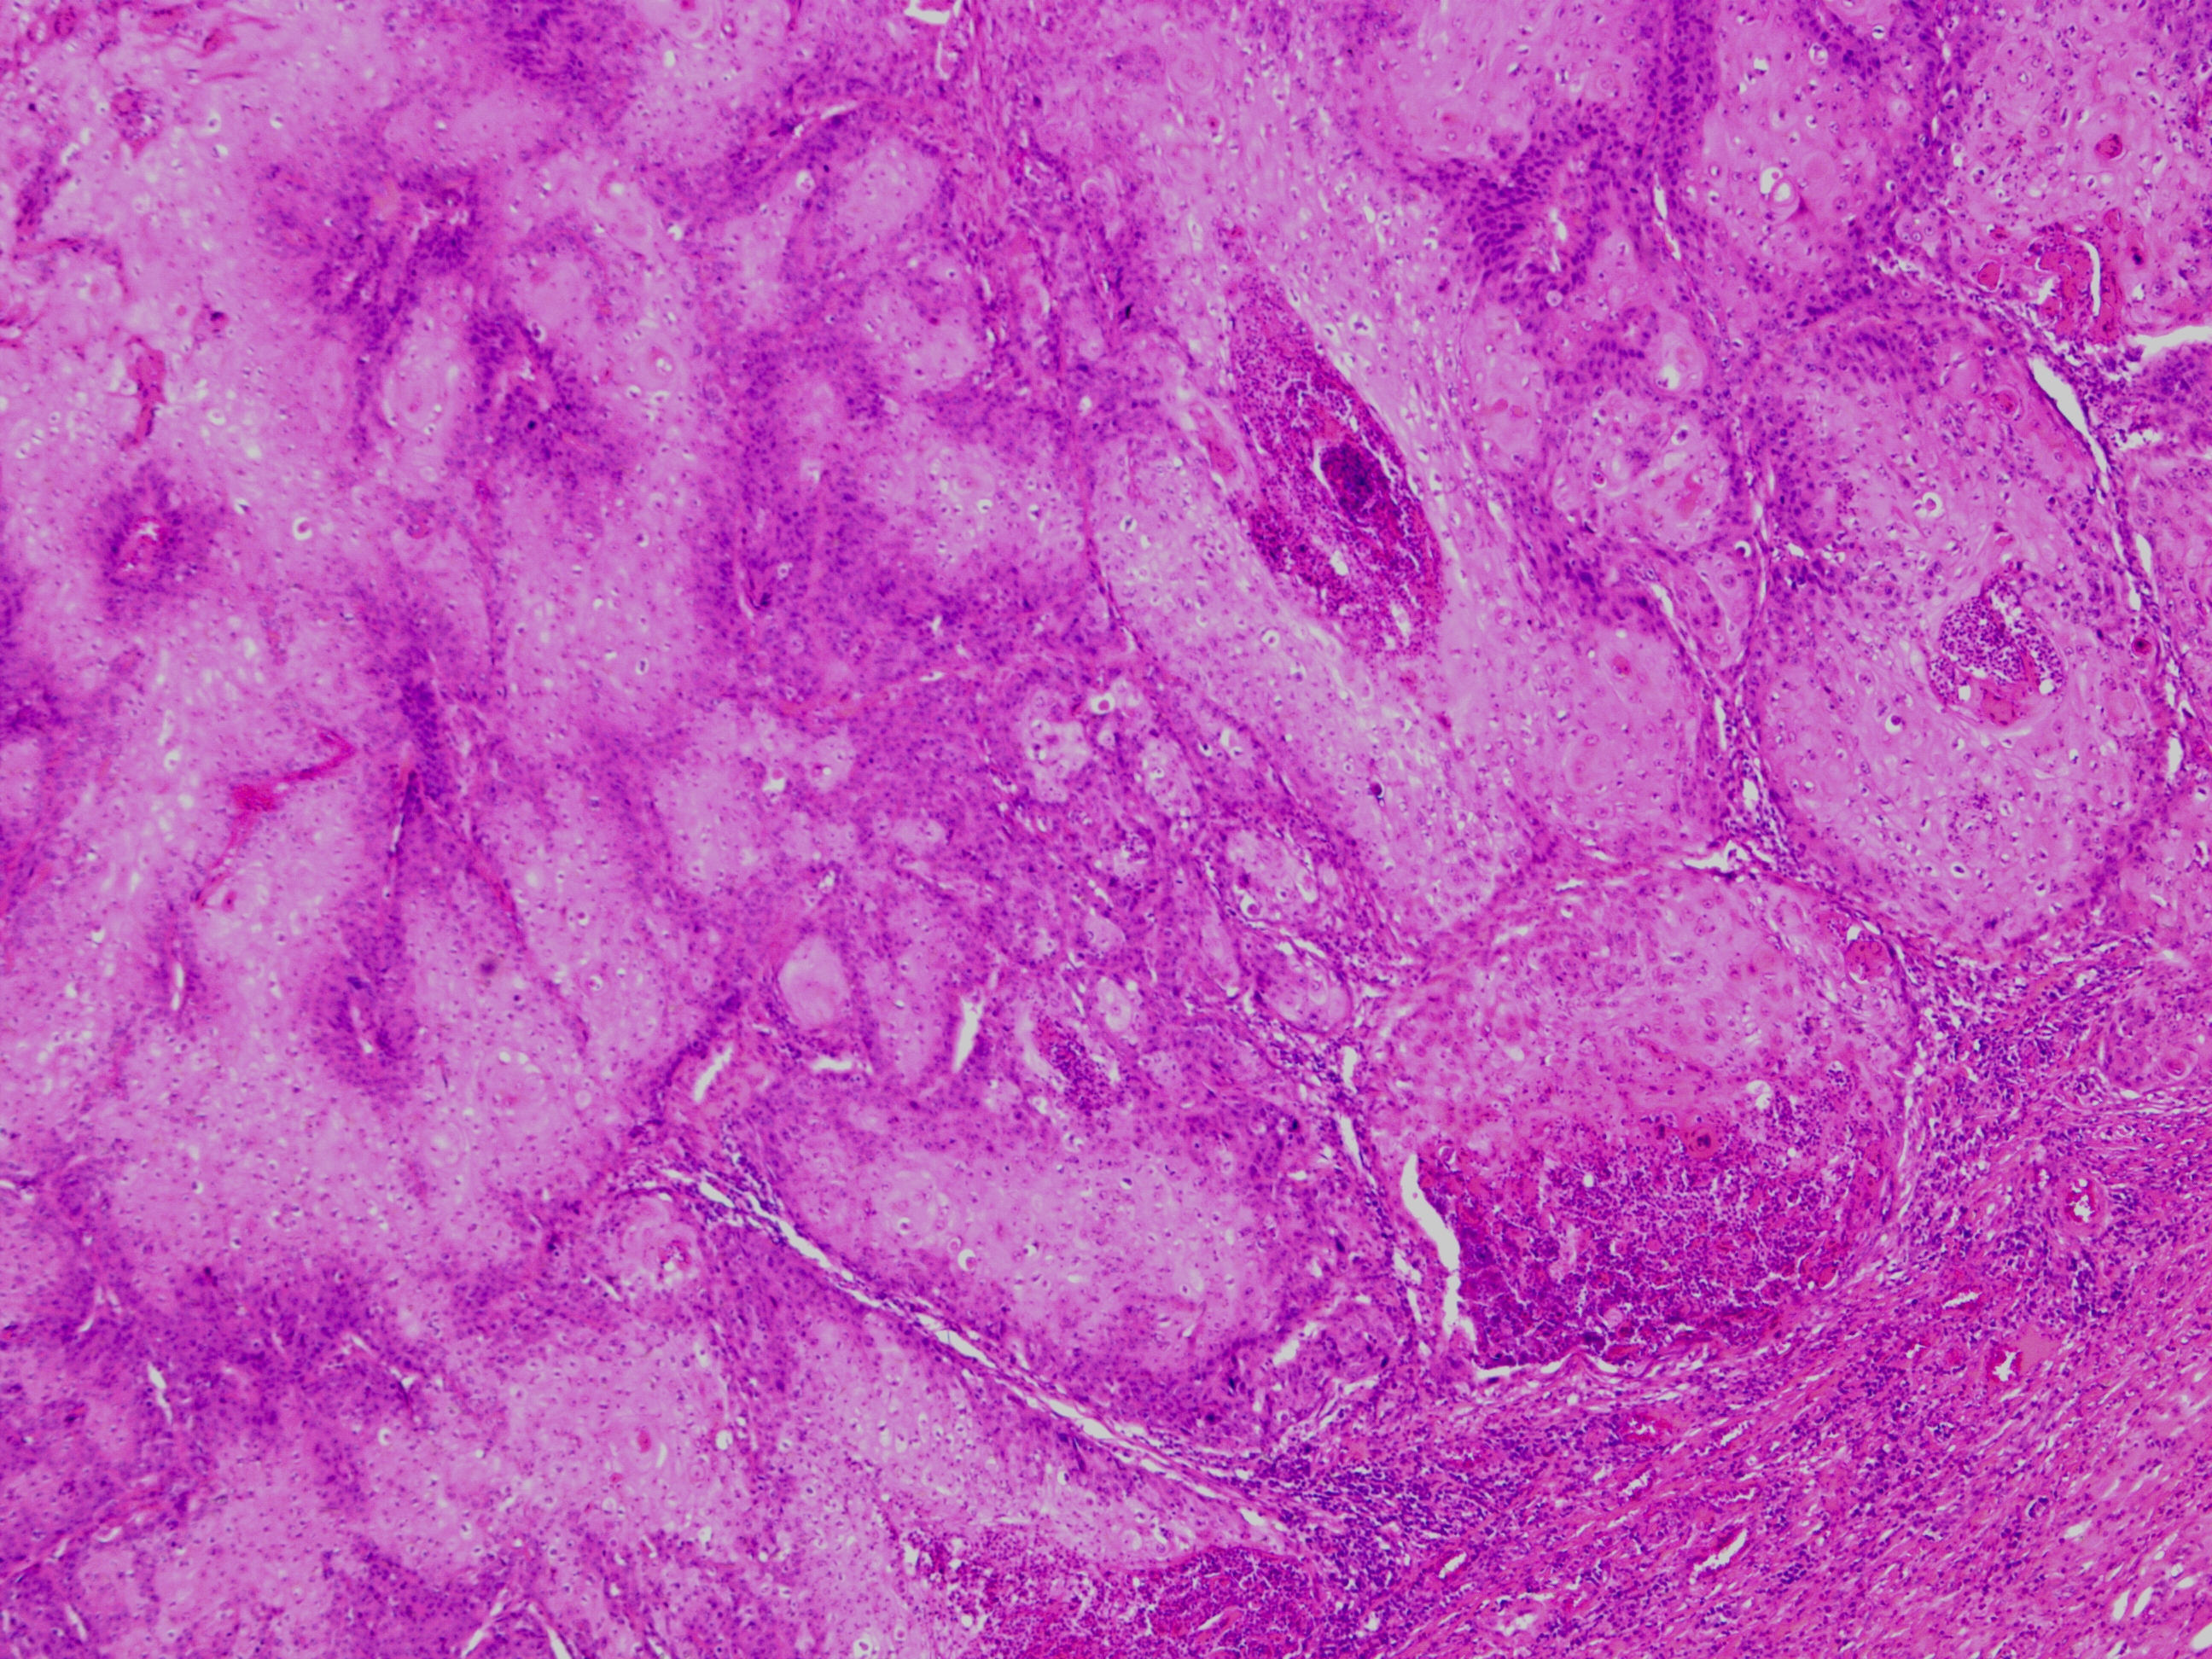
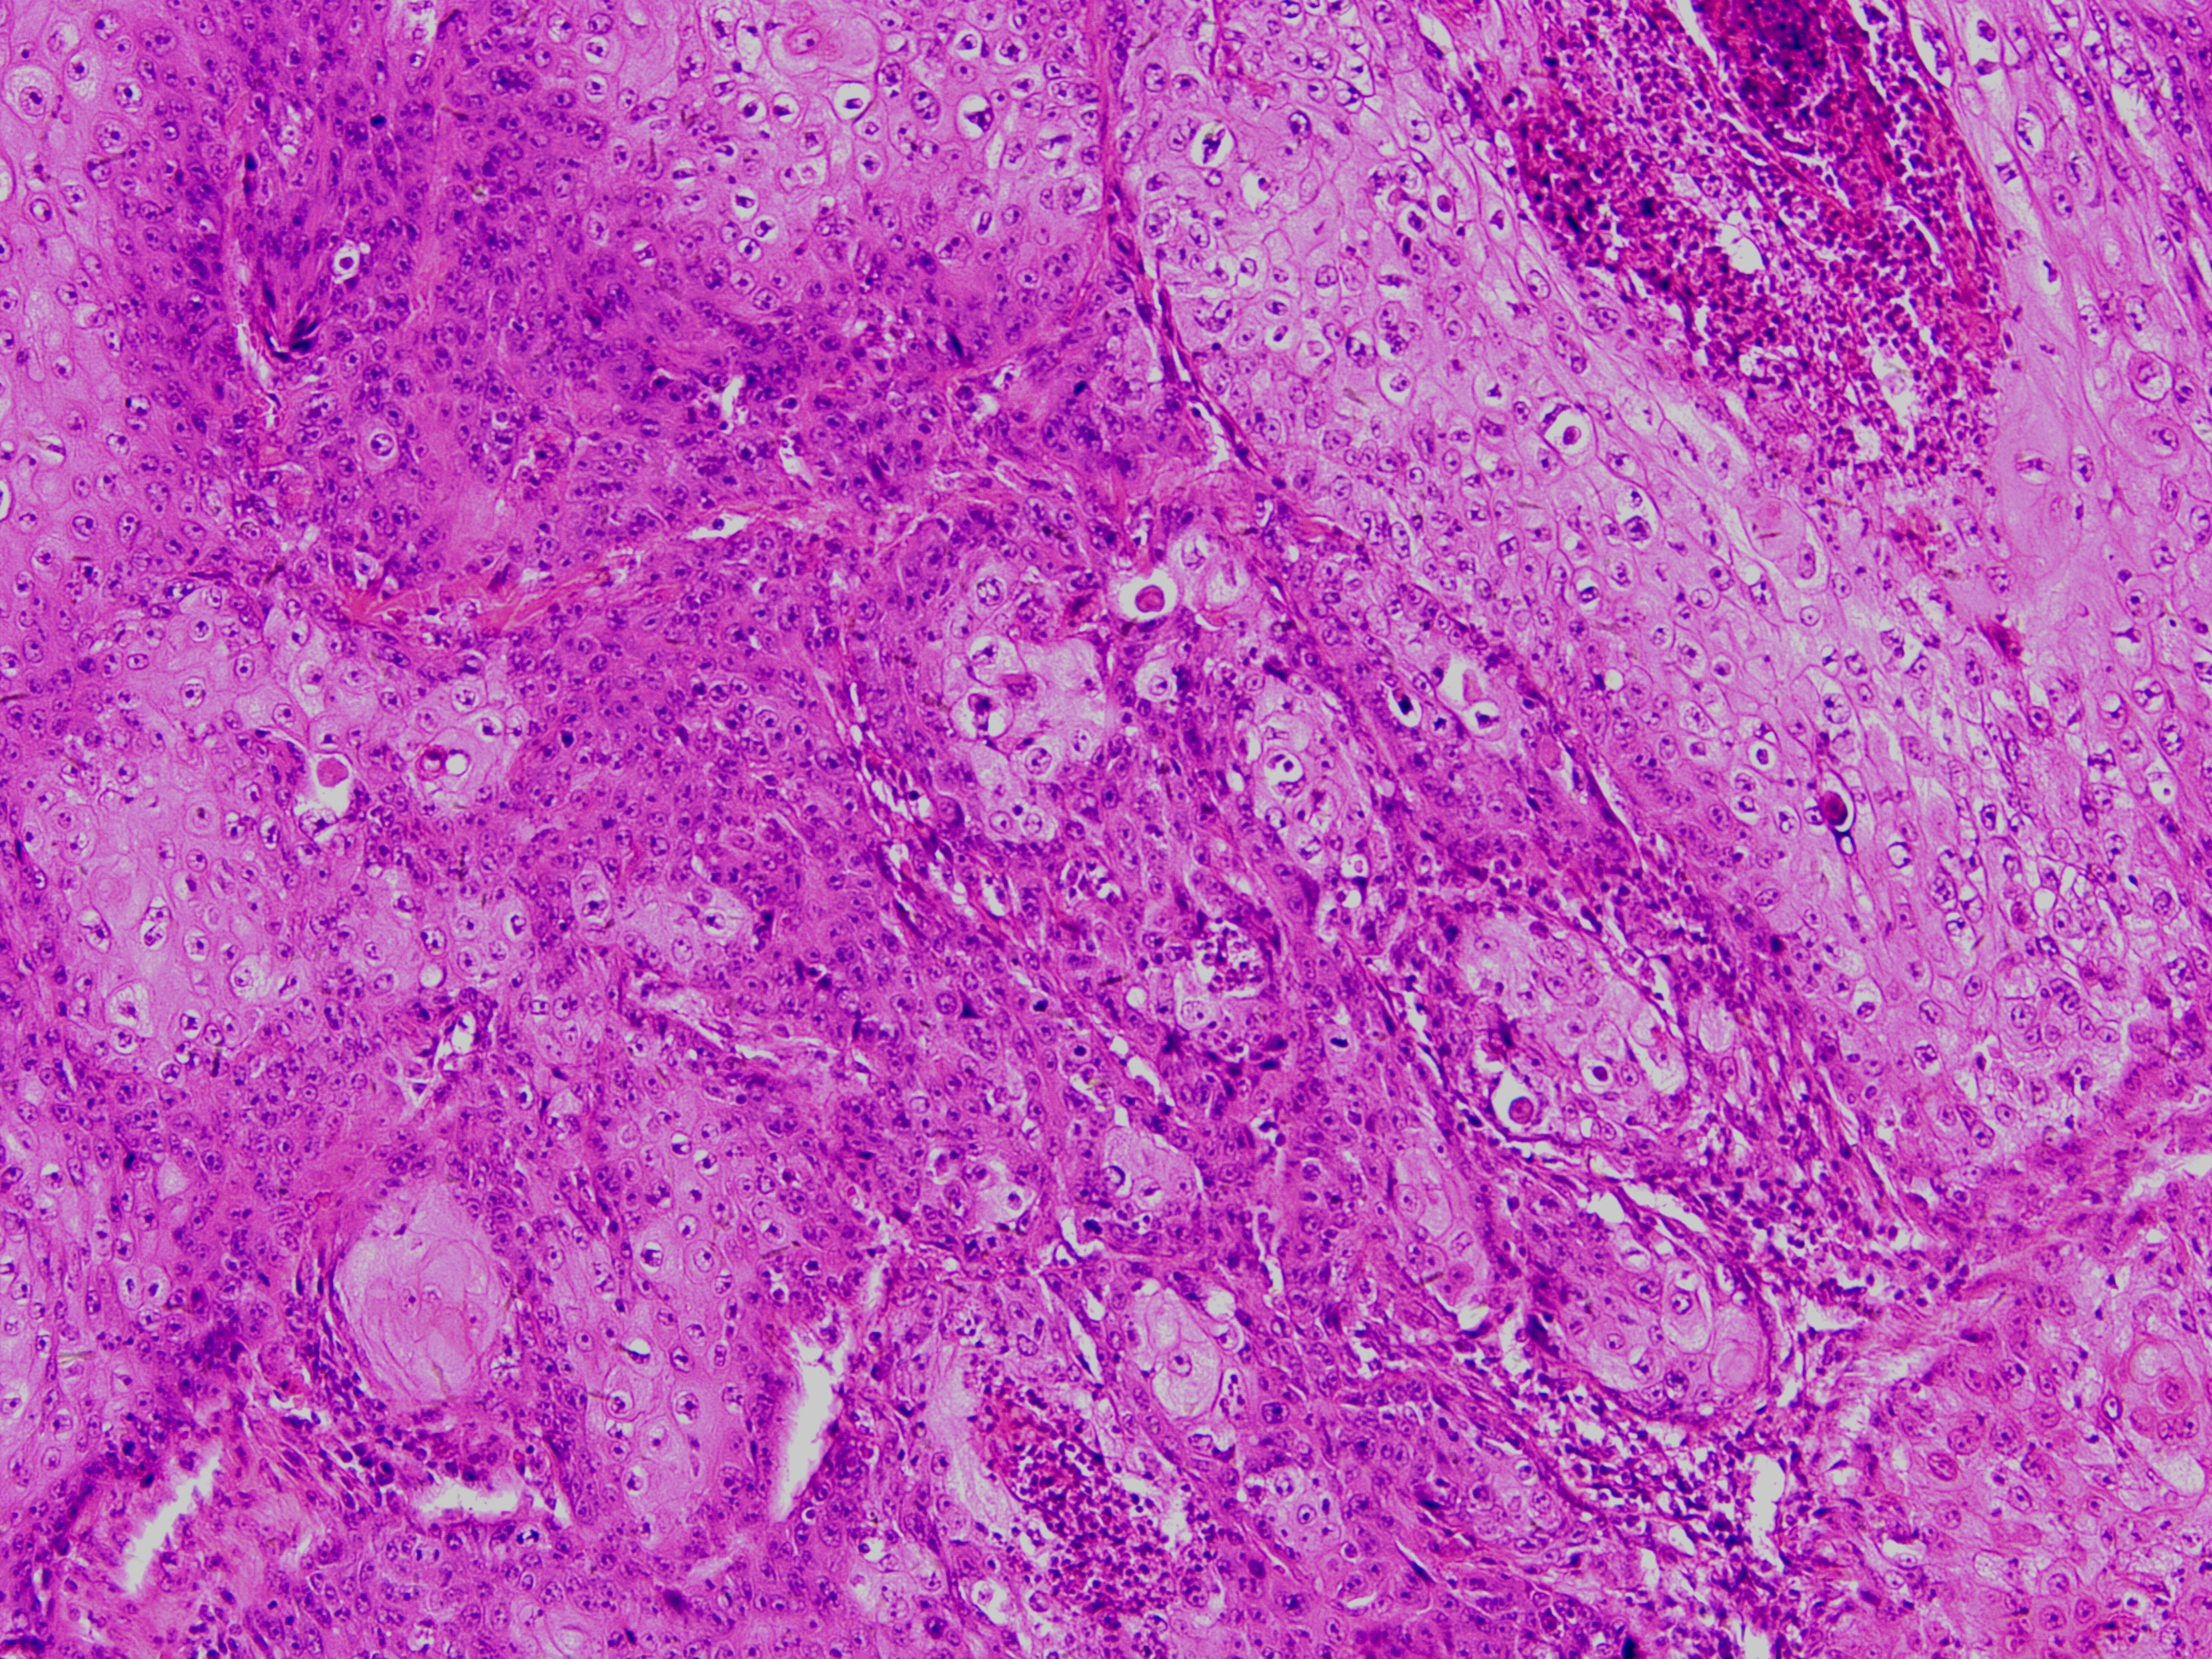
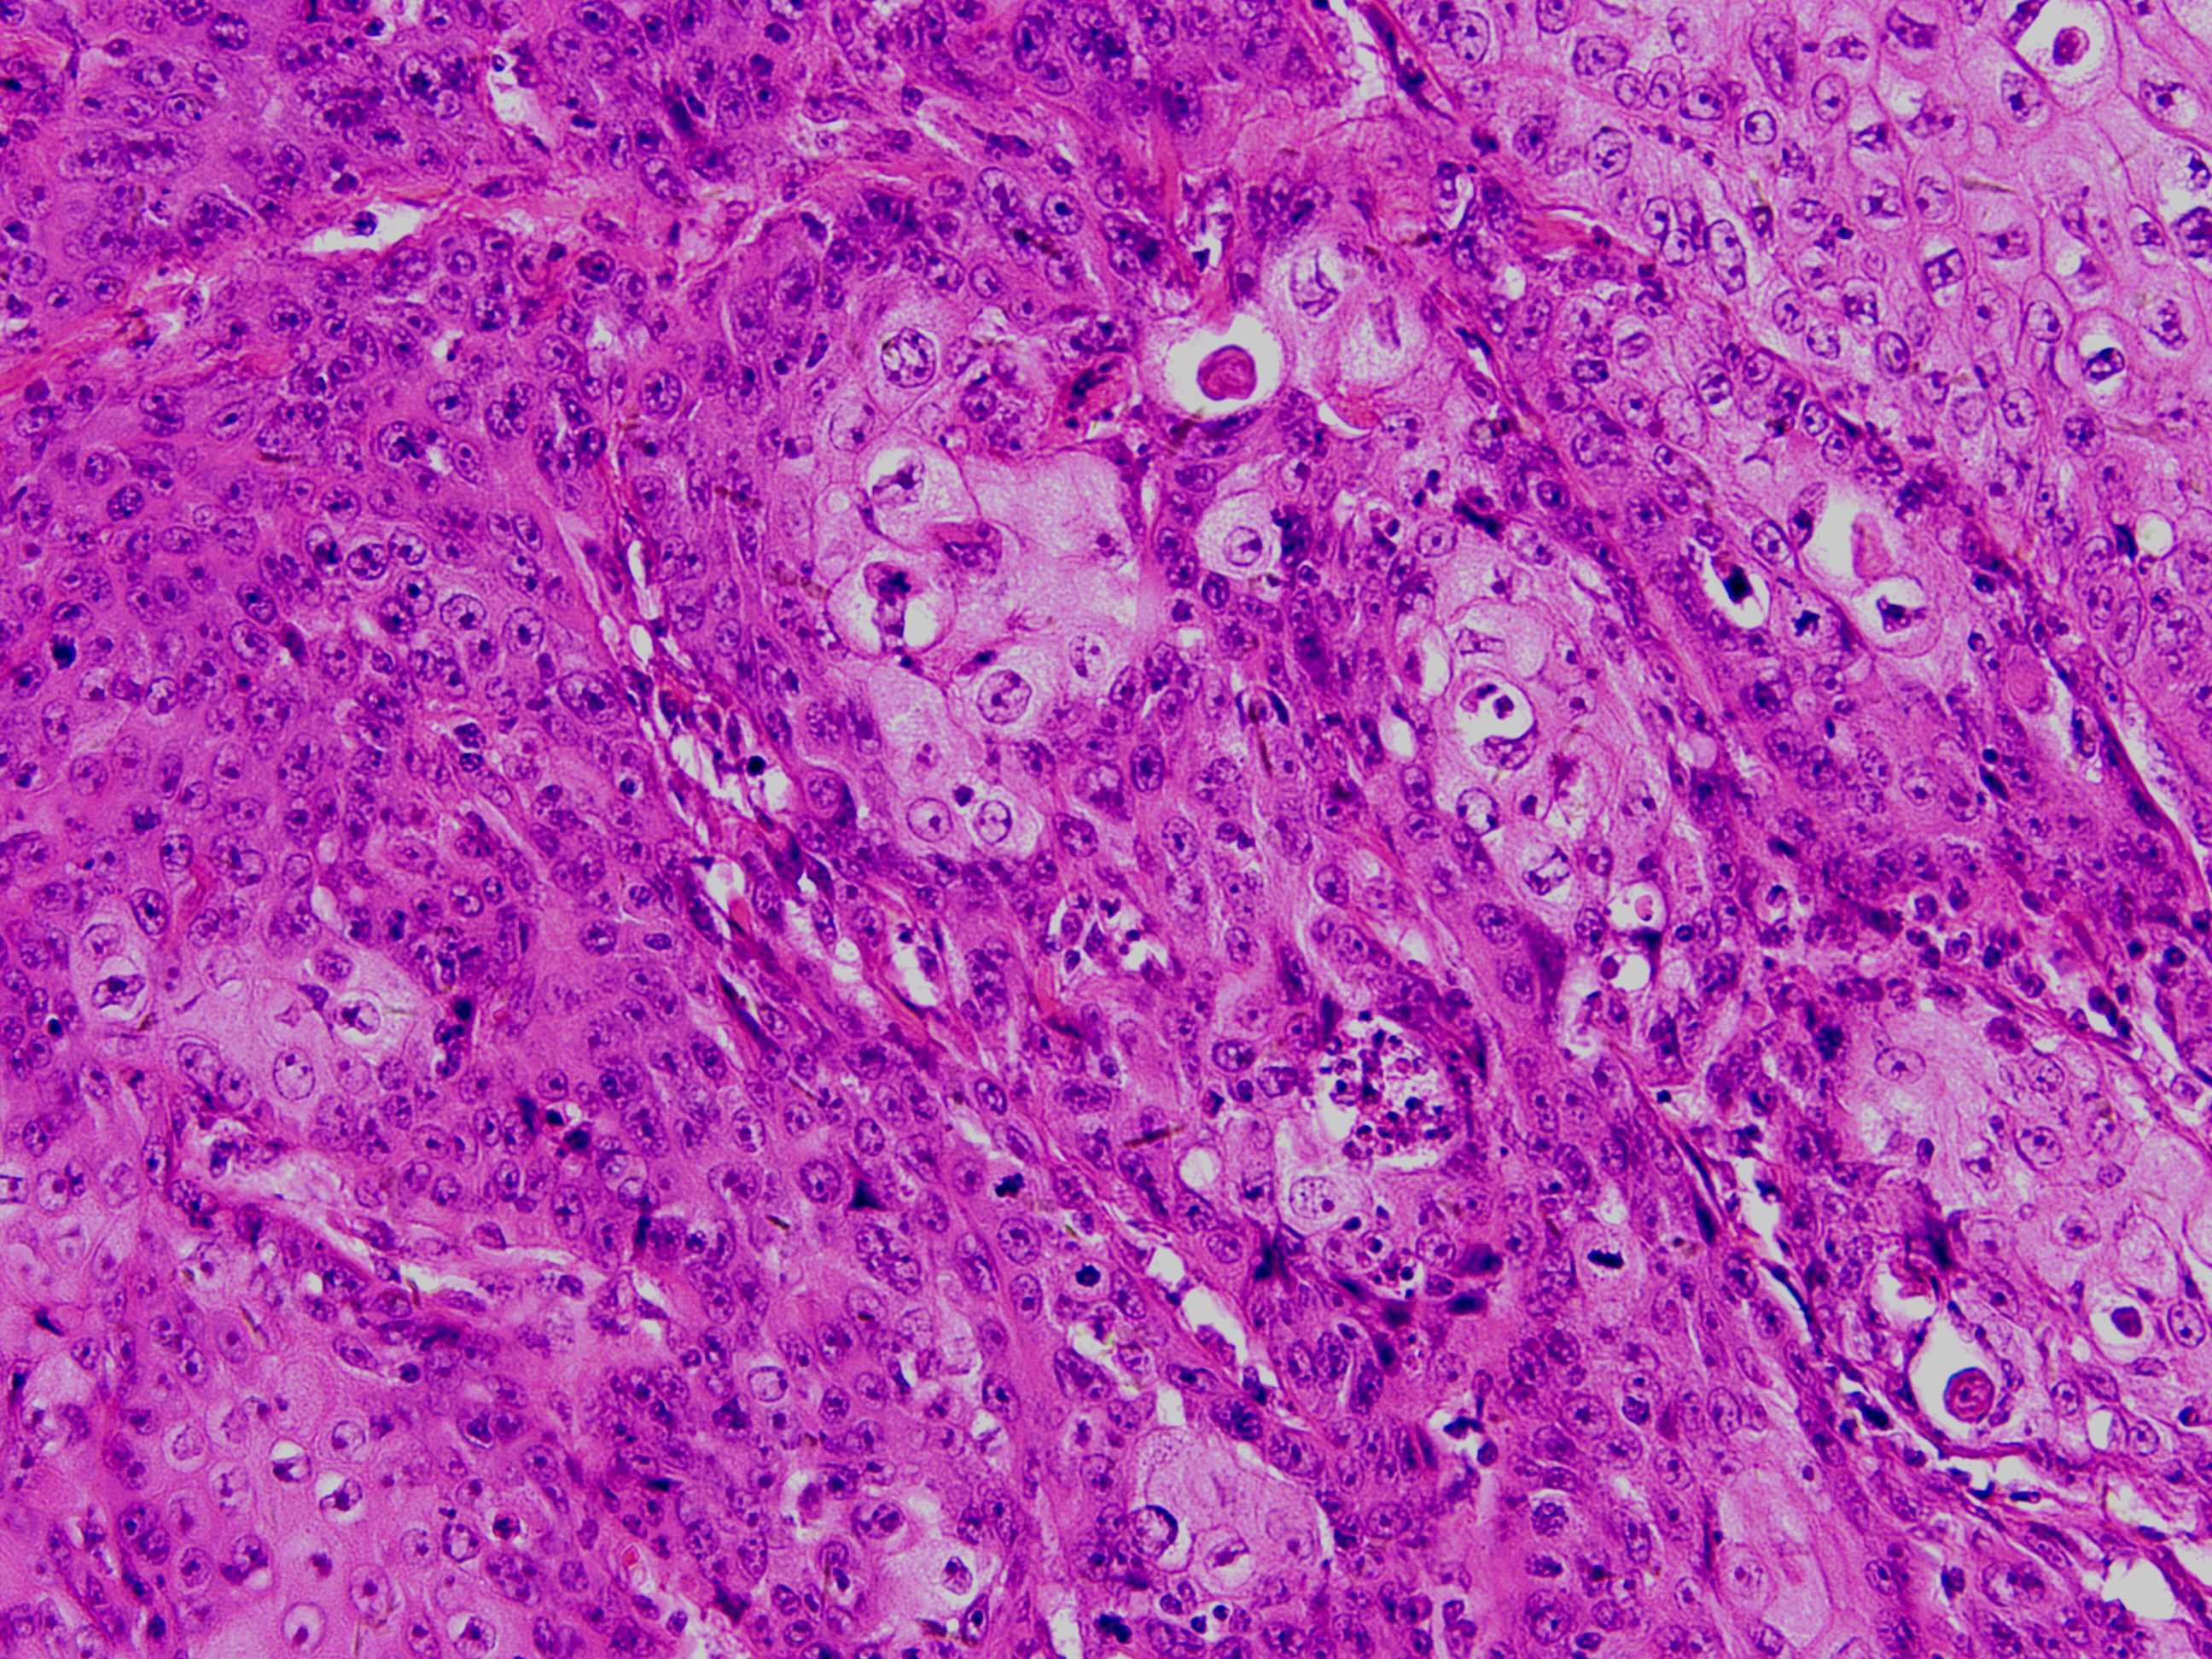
Three views of one area at ×40, ×100 and ×200, in that order: a lesion removed from the gingiva or jaw, stained with H&E, showing the center of the lesion.
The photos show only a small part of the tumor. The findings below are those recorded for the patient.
The tumor was diagnosed as moderately differentiated oral squamous cell carcinoma. The record shows no perineural invasion (PNI), vascular invasion or lymph node metastasis. The surgical margin was negative.